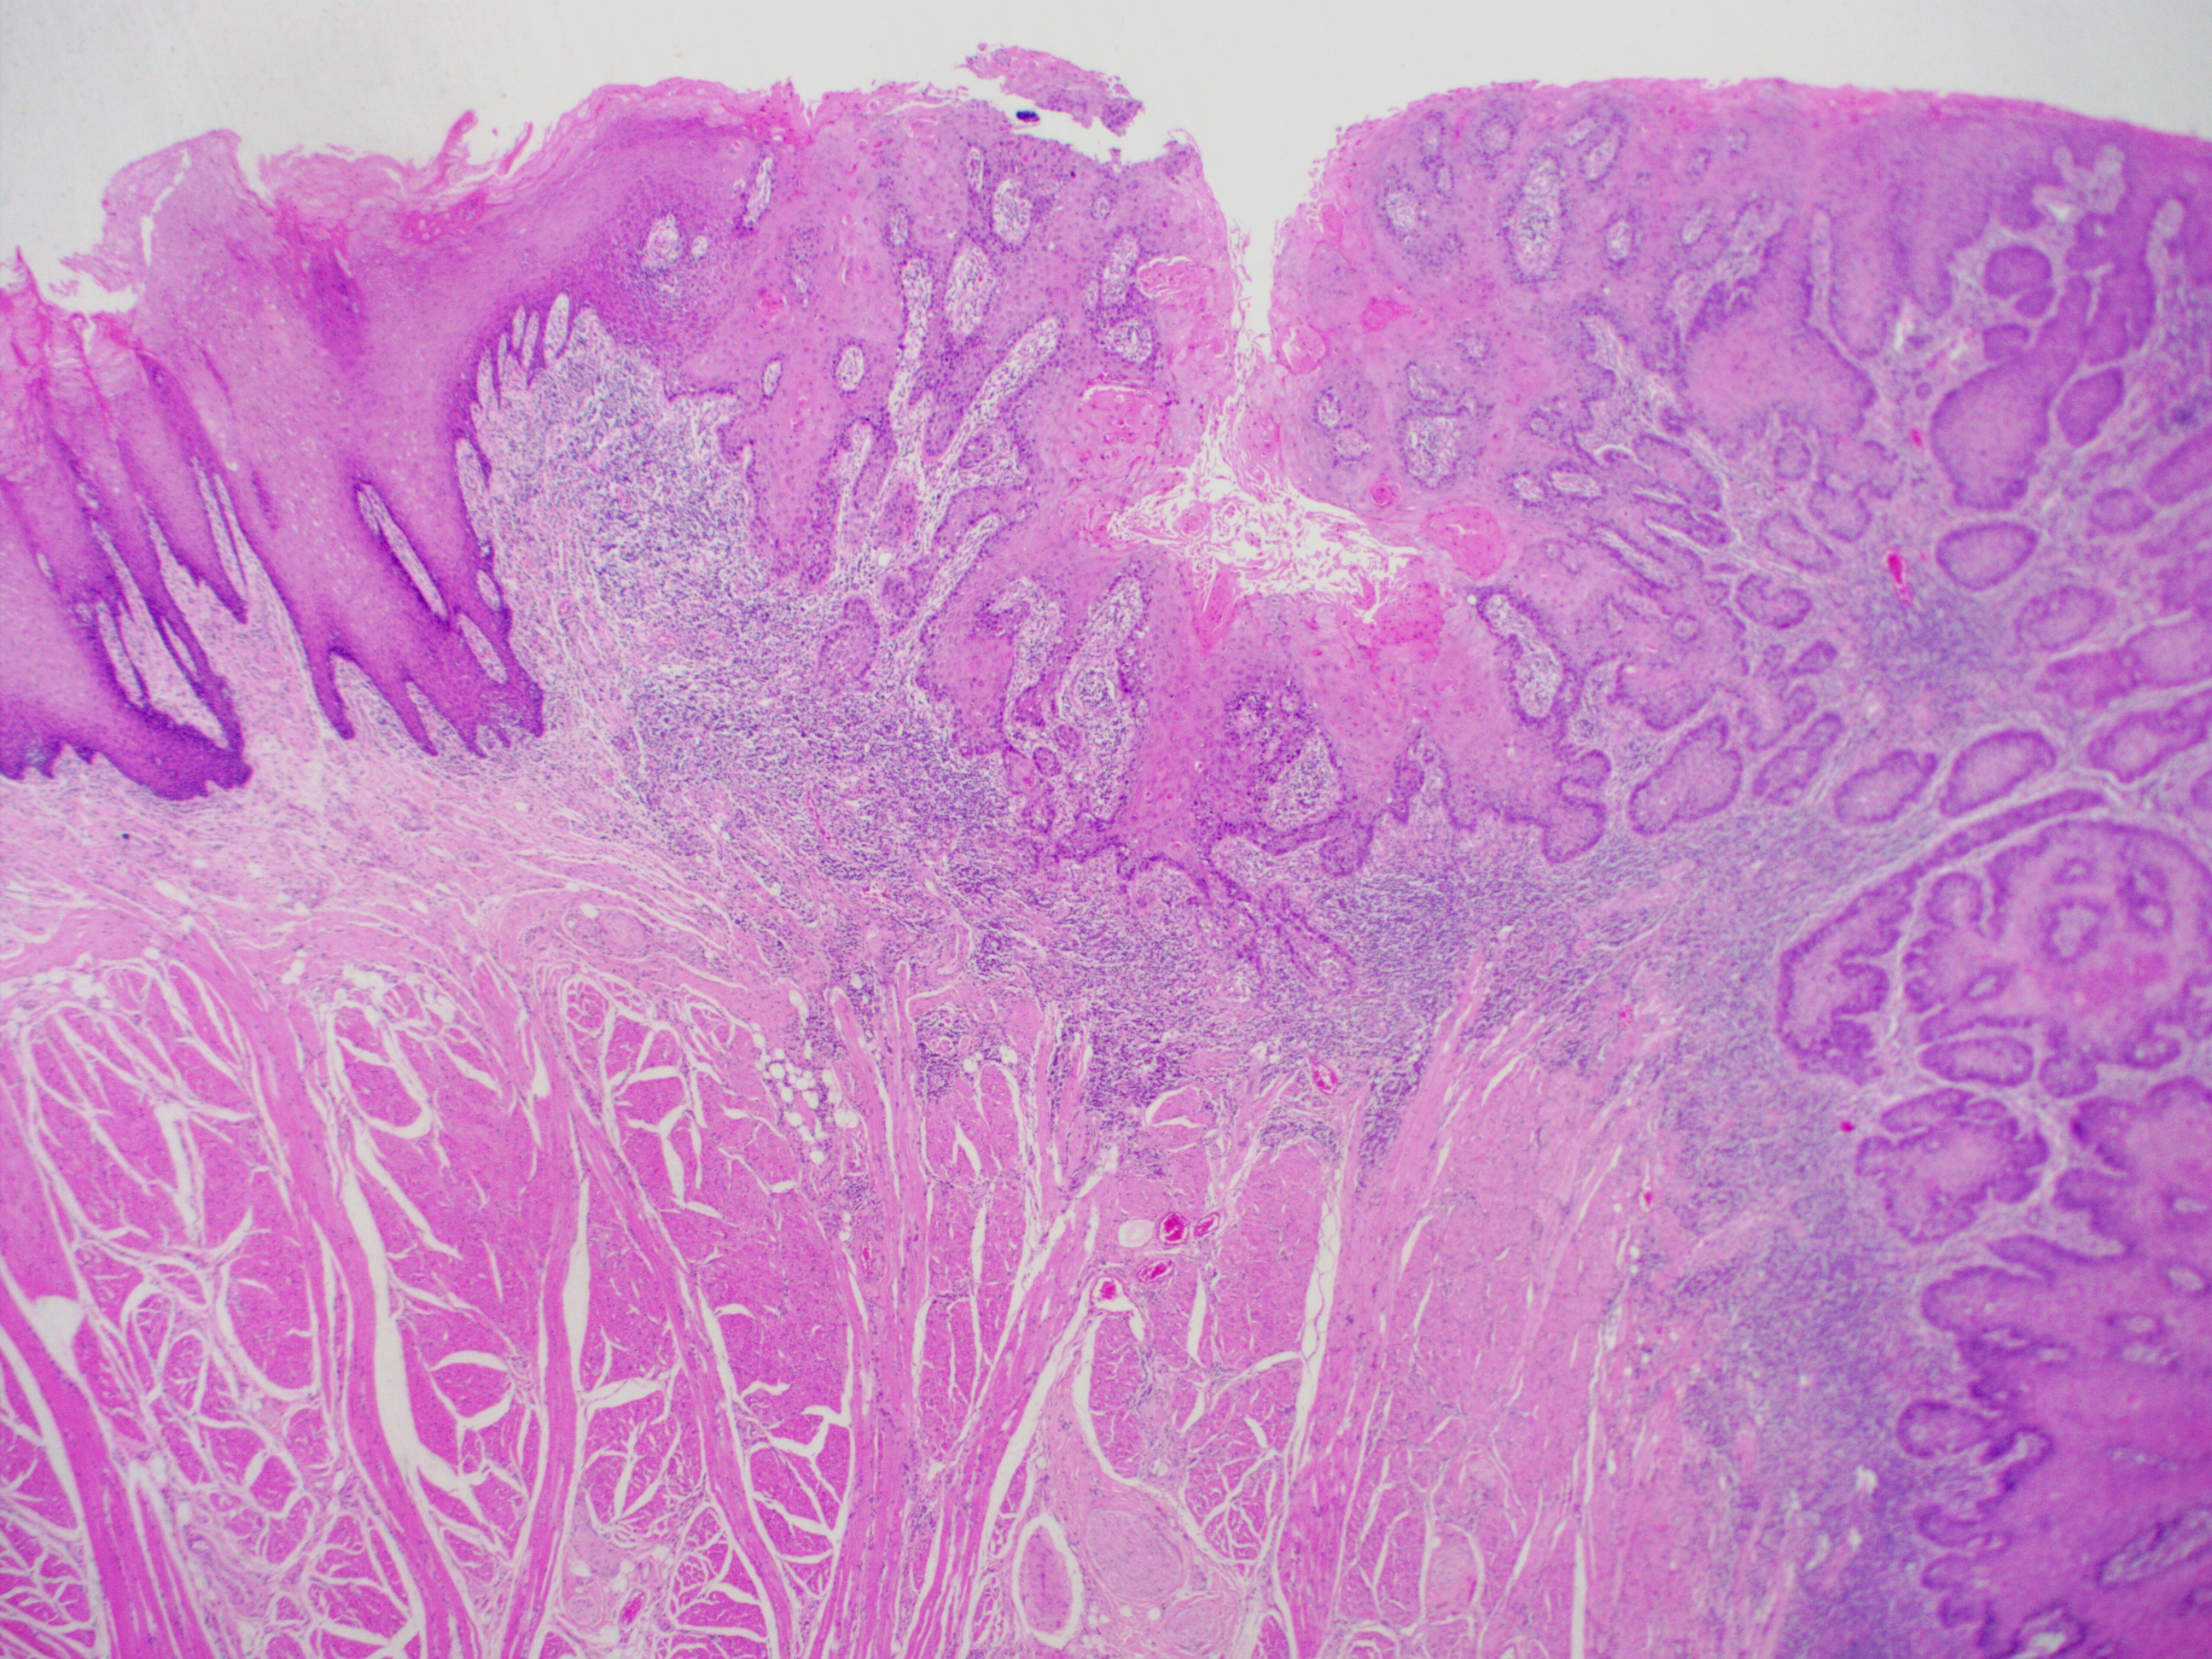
Figure 1. H&E, total magnification 20×.
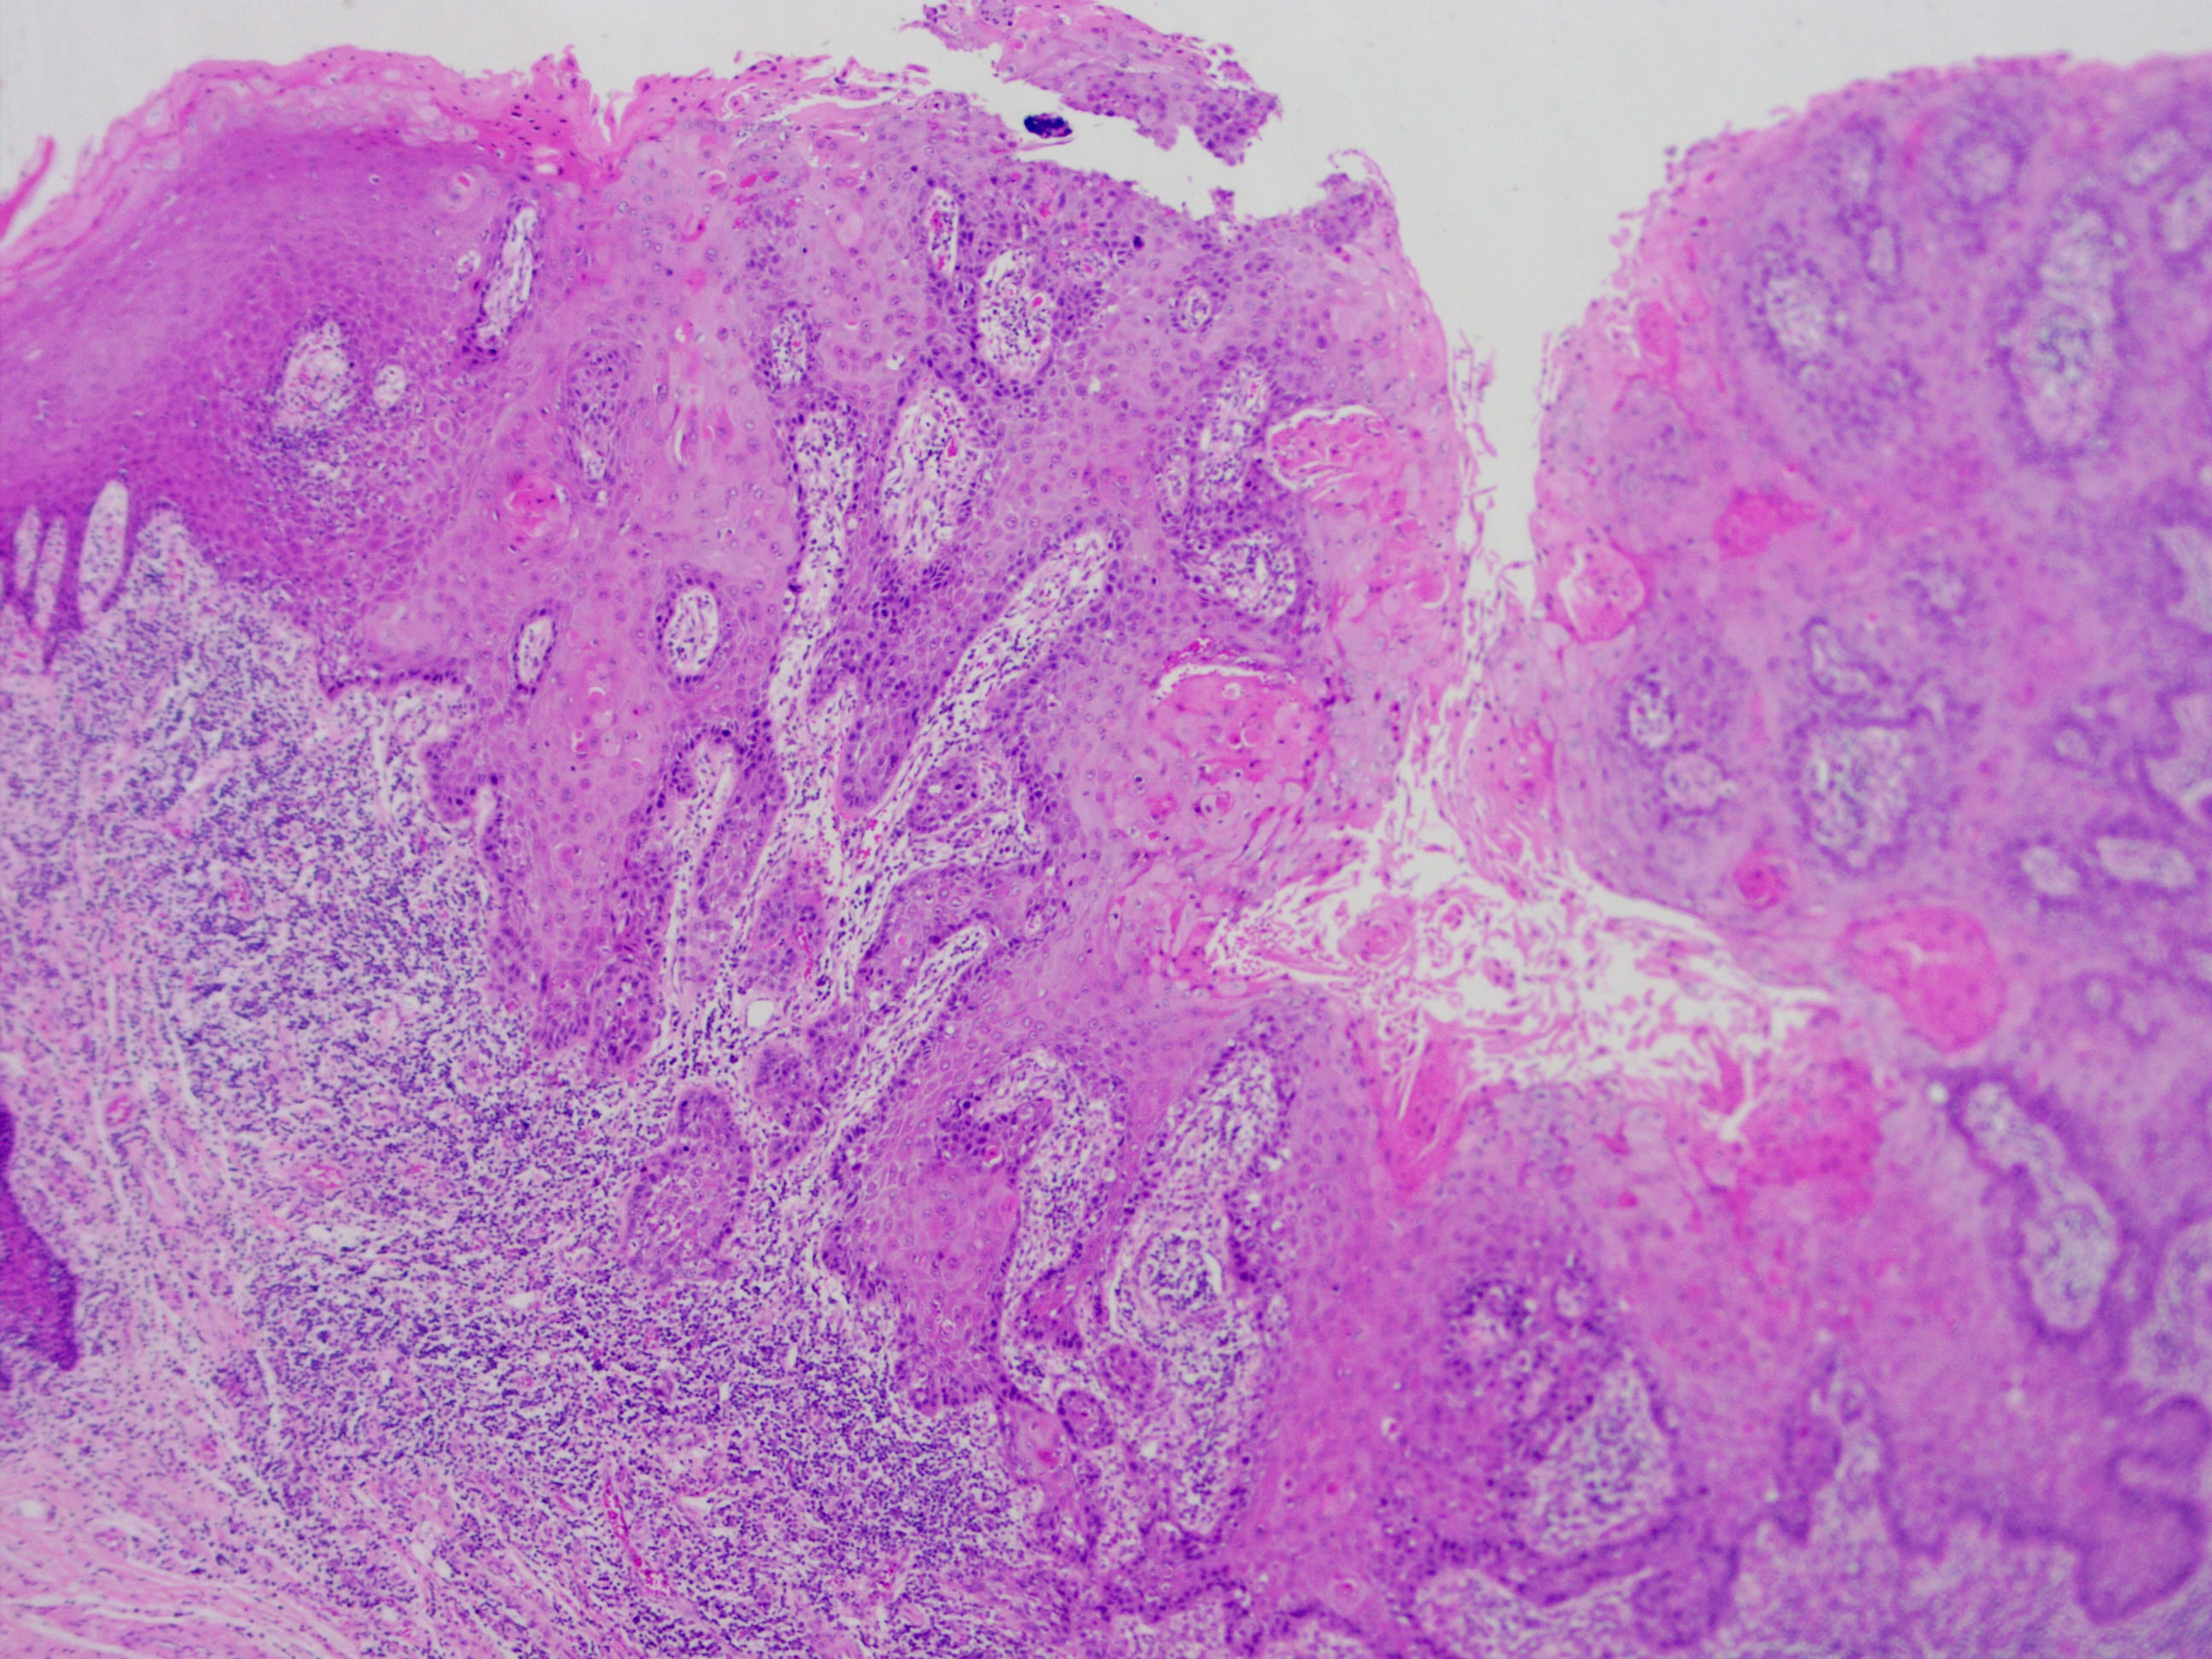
Figure 2. H&E, total magnification 40×.
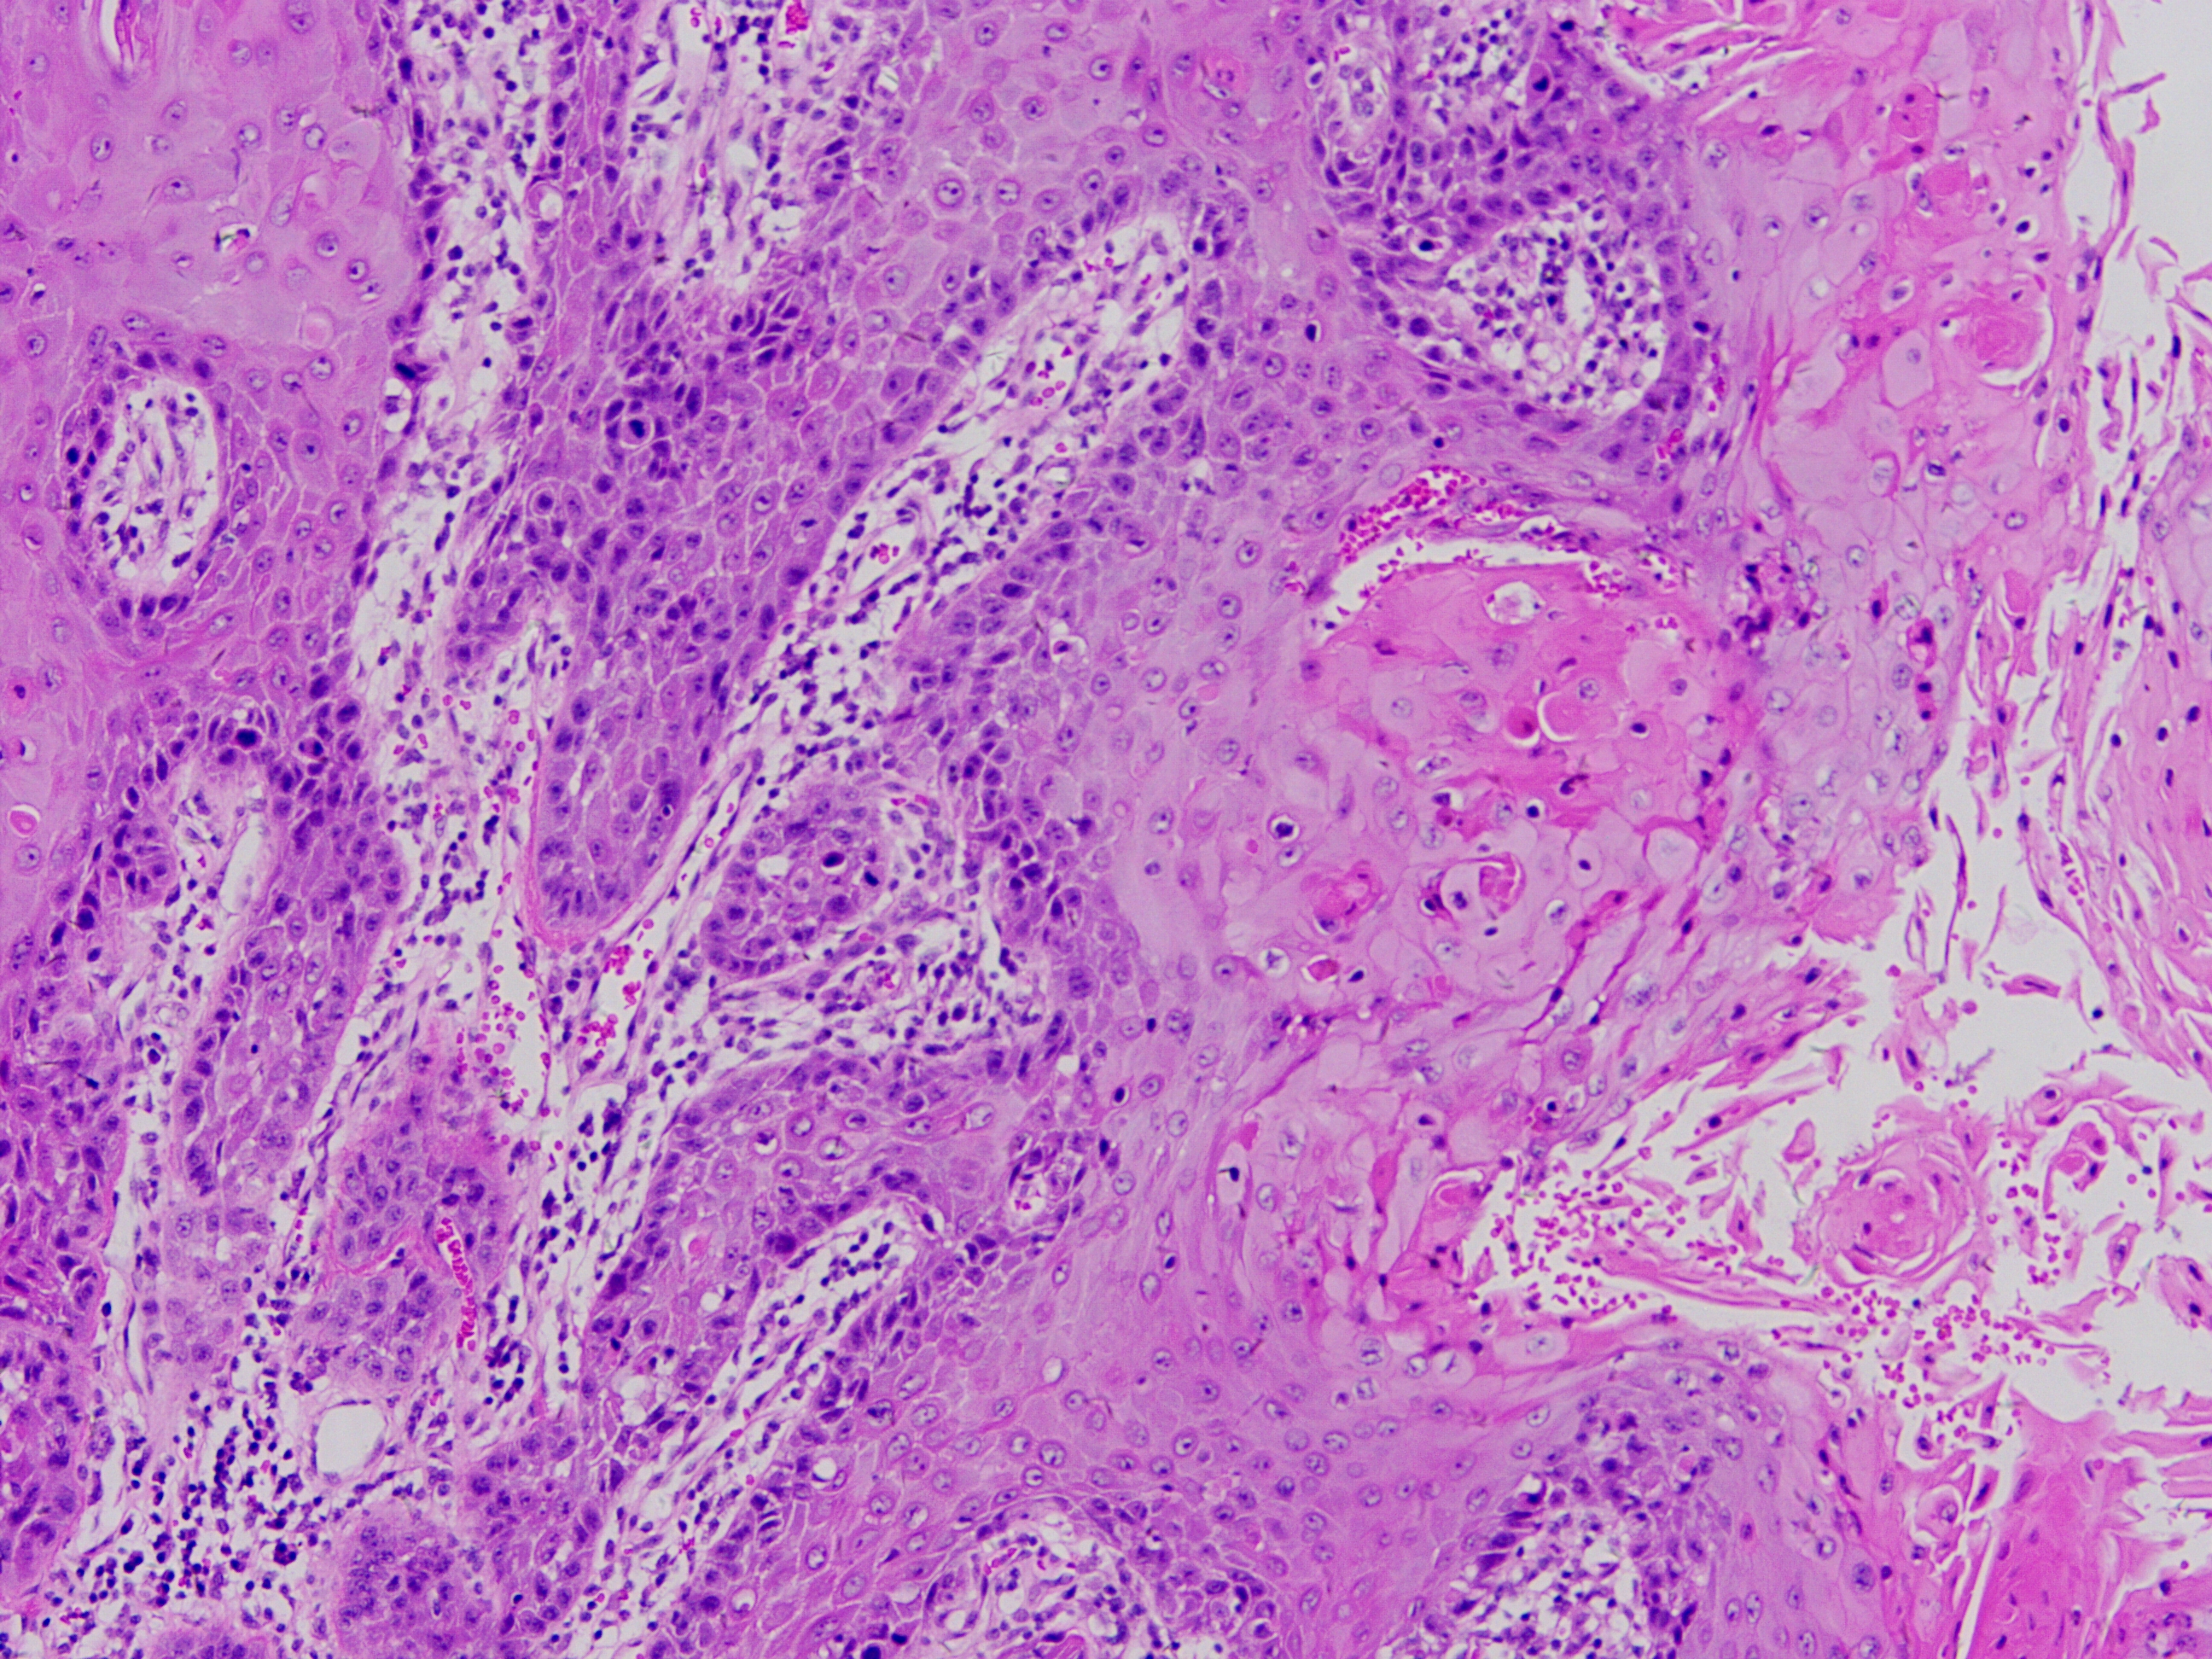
Figure 3. H&E, total magnification 100×.
Paraffin section from the tongue, H&E: three views of one area from the tumor.
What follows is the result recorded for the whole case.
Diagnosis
Well differentiated oral squamous cell carcinoma.